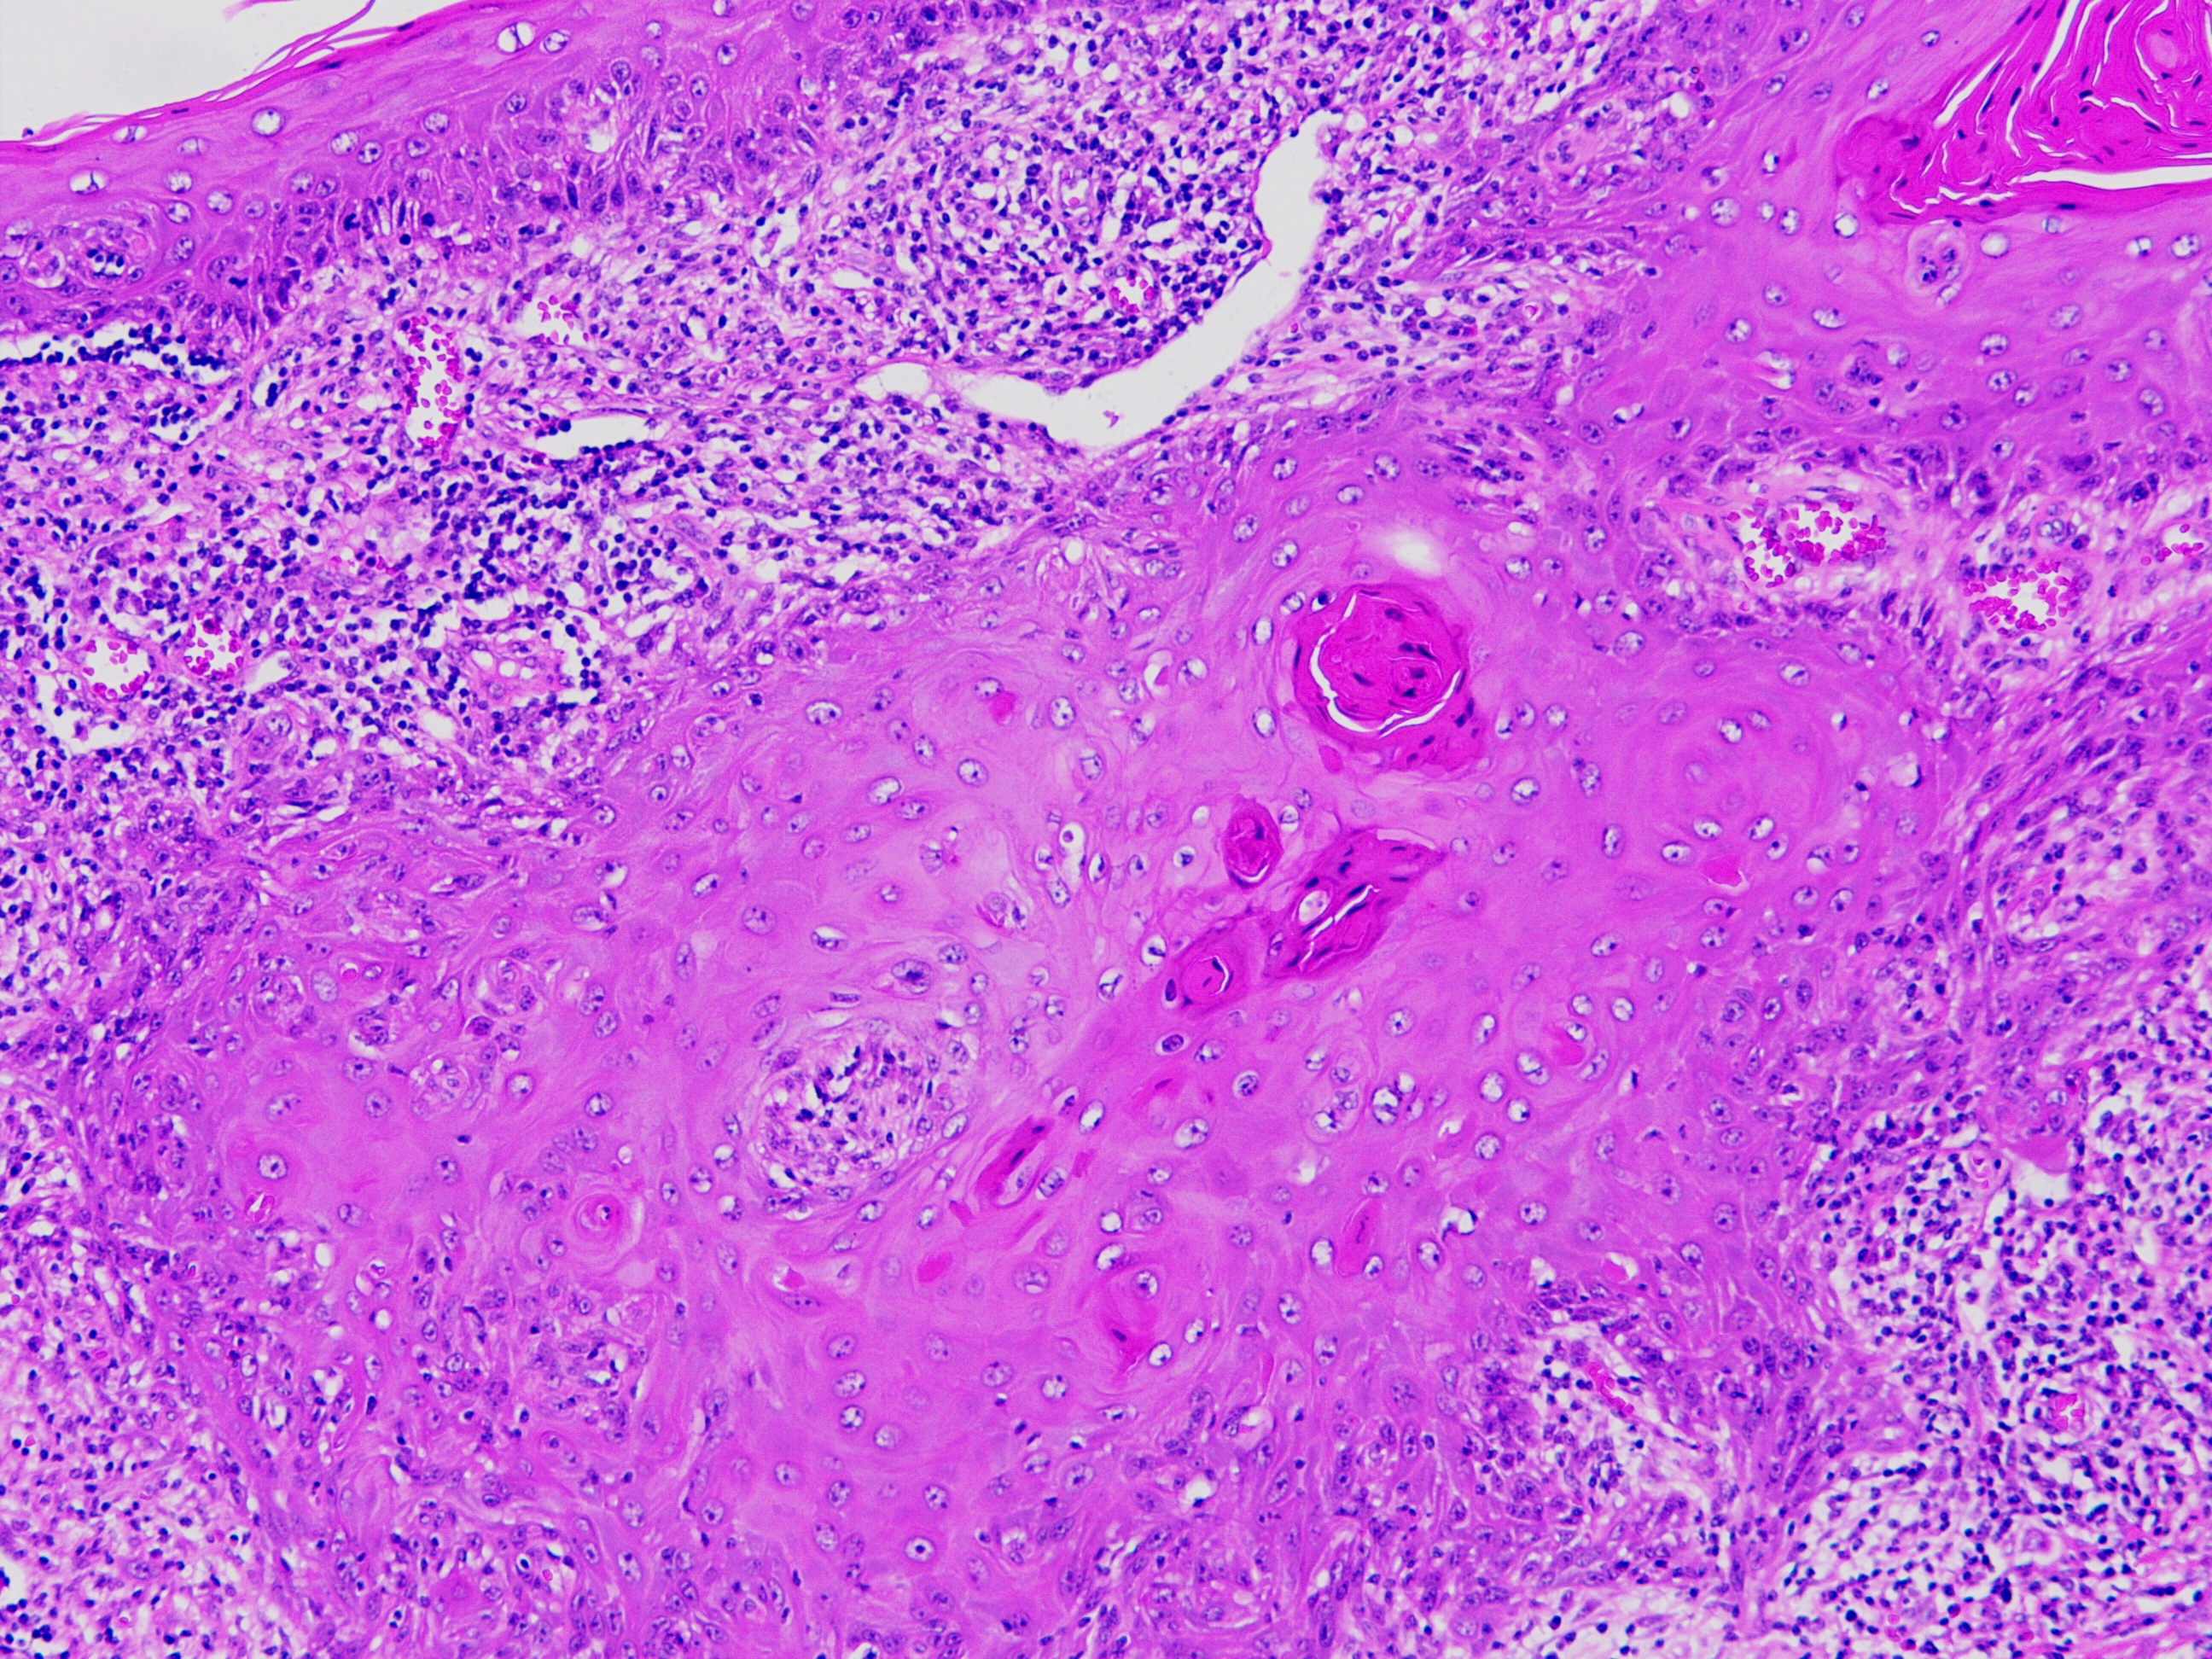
View 1: original magnification ×100.
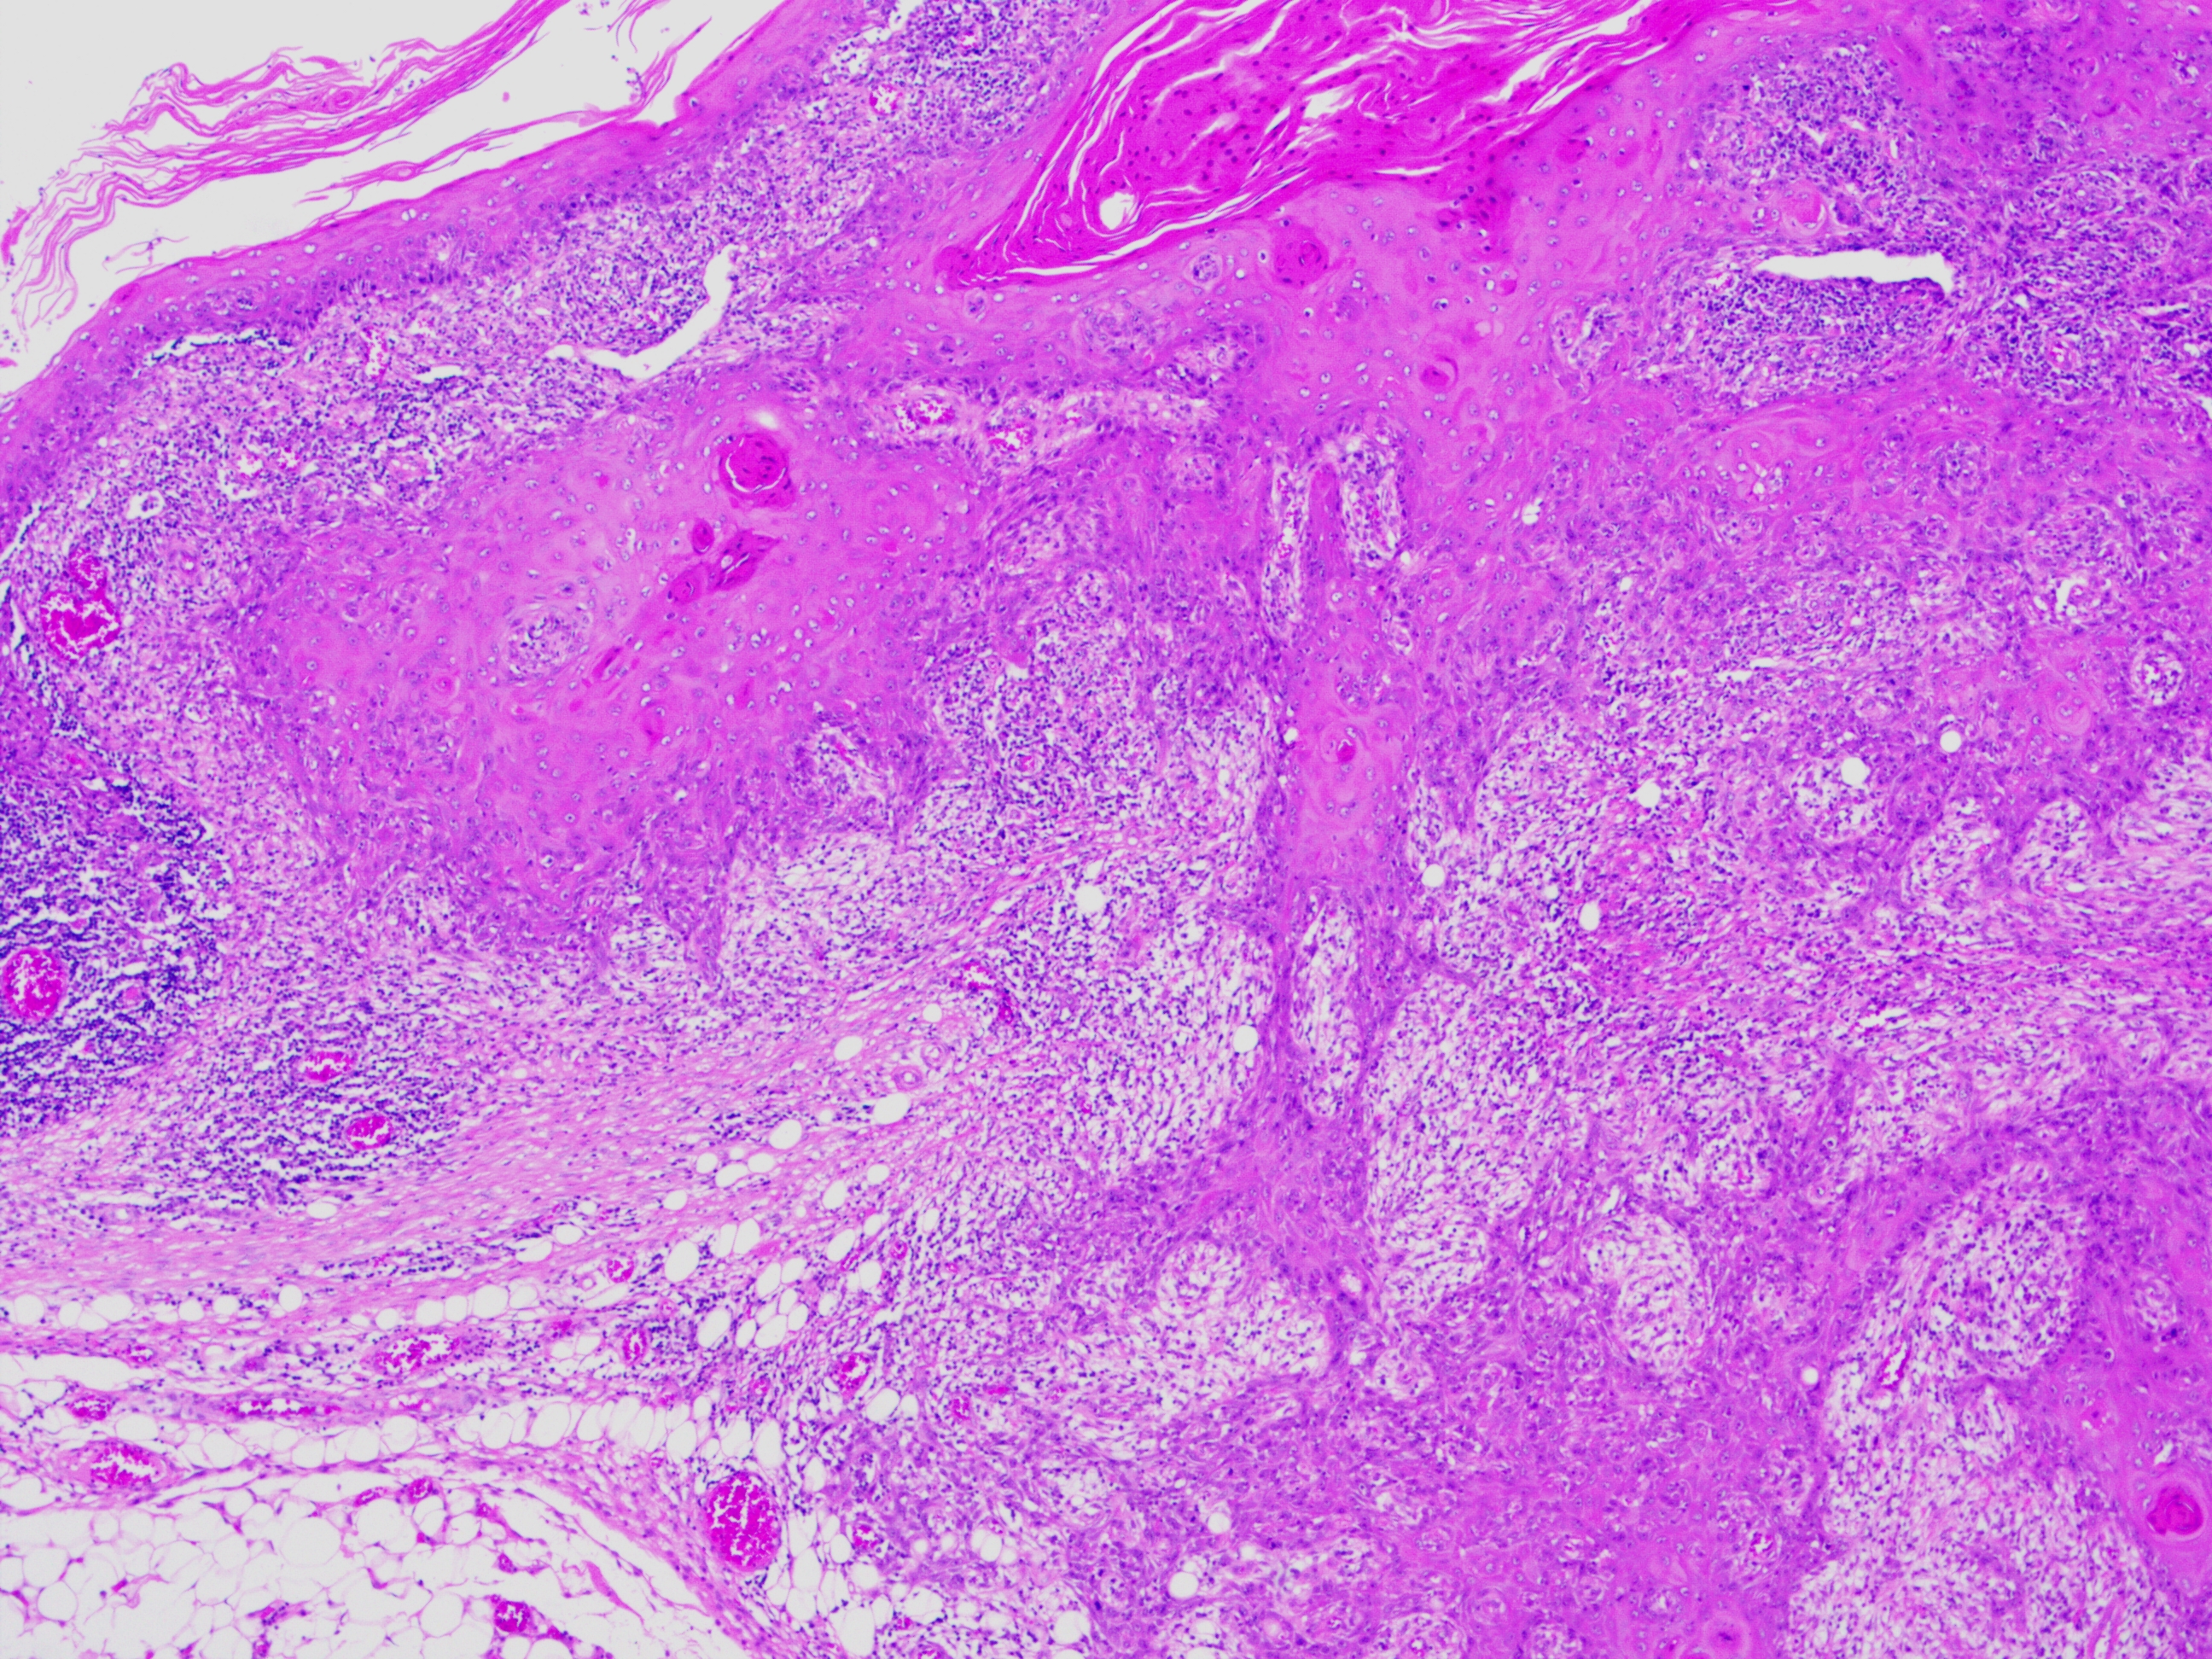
View 2: original magnification ×40.
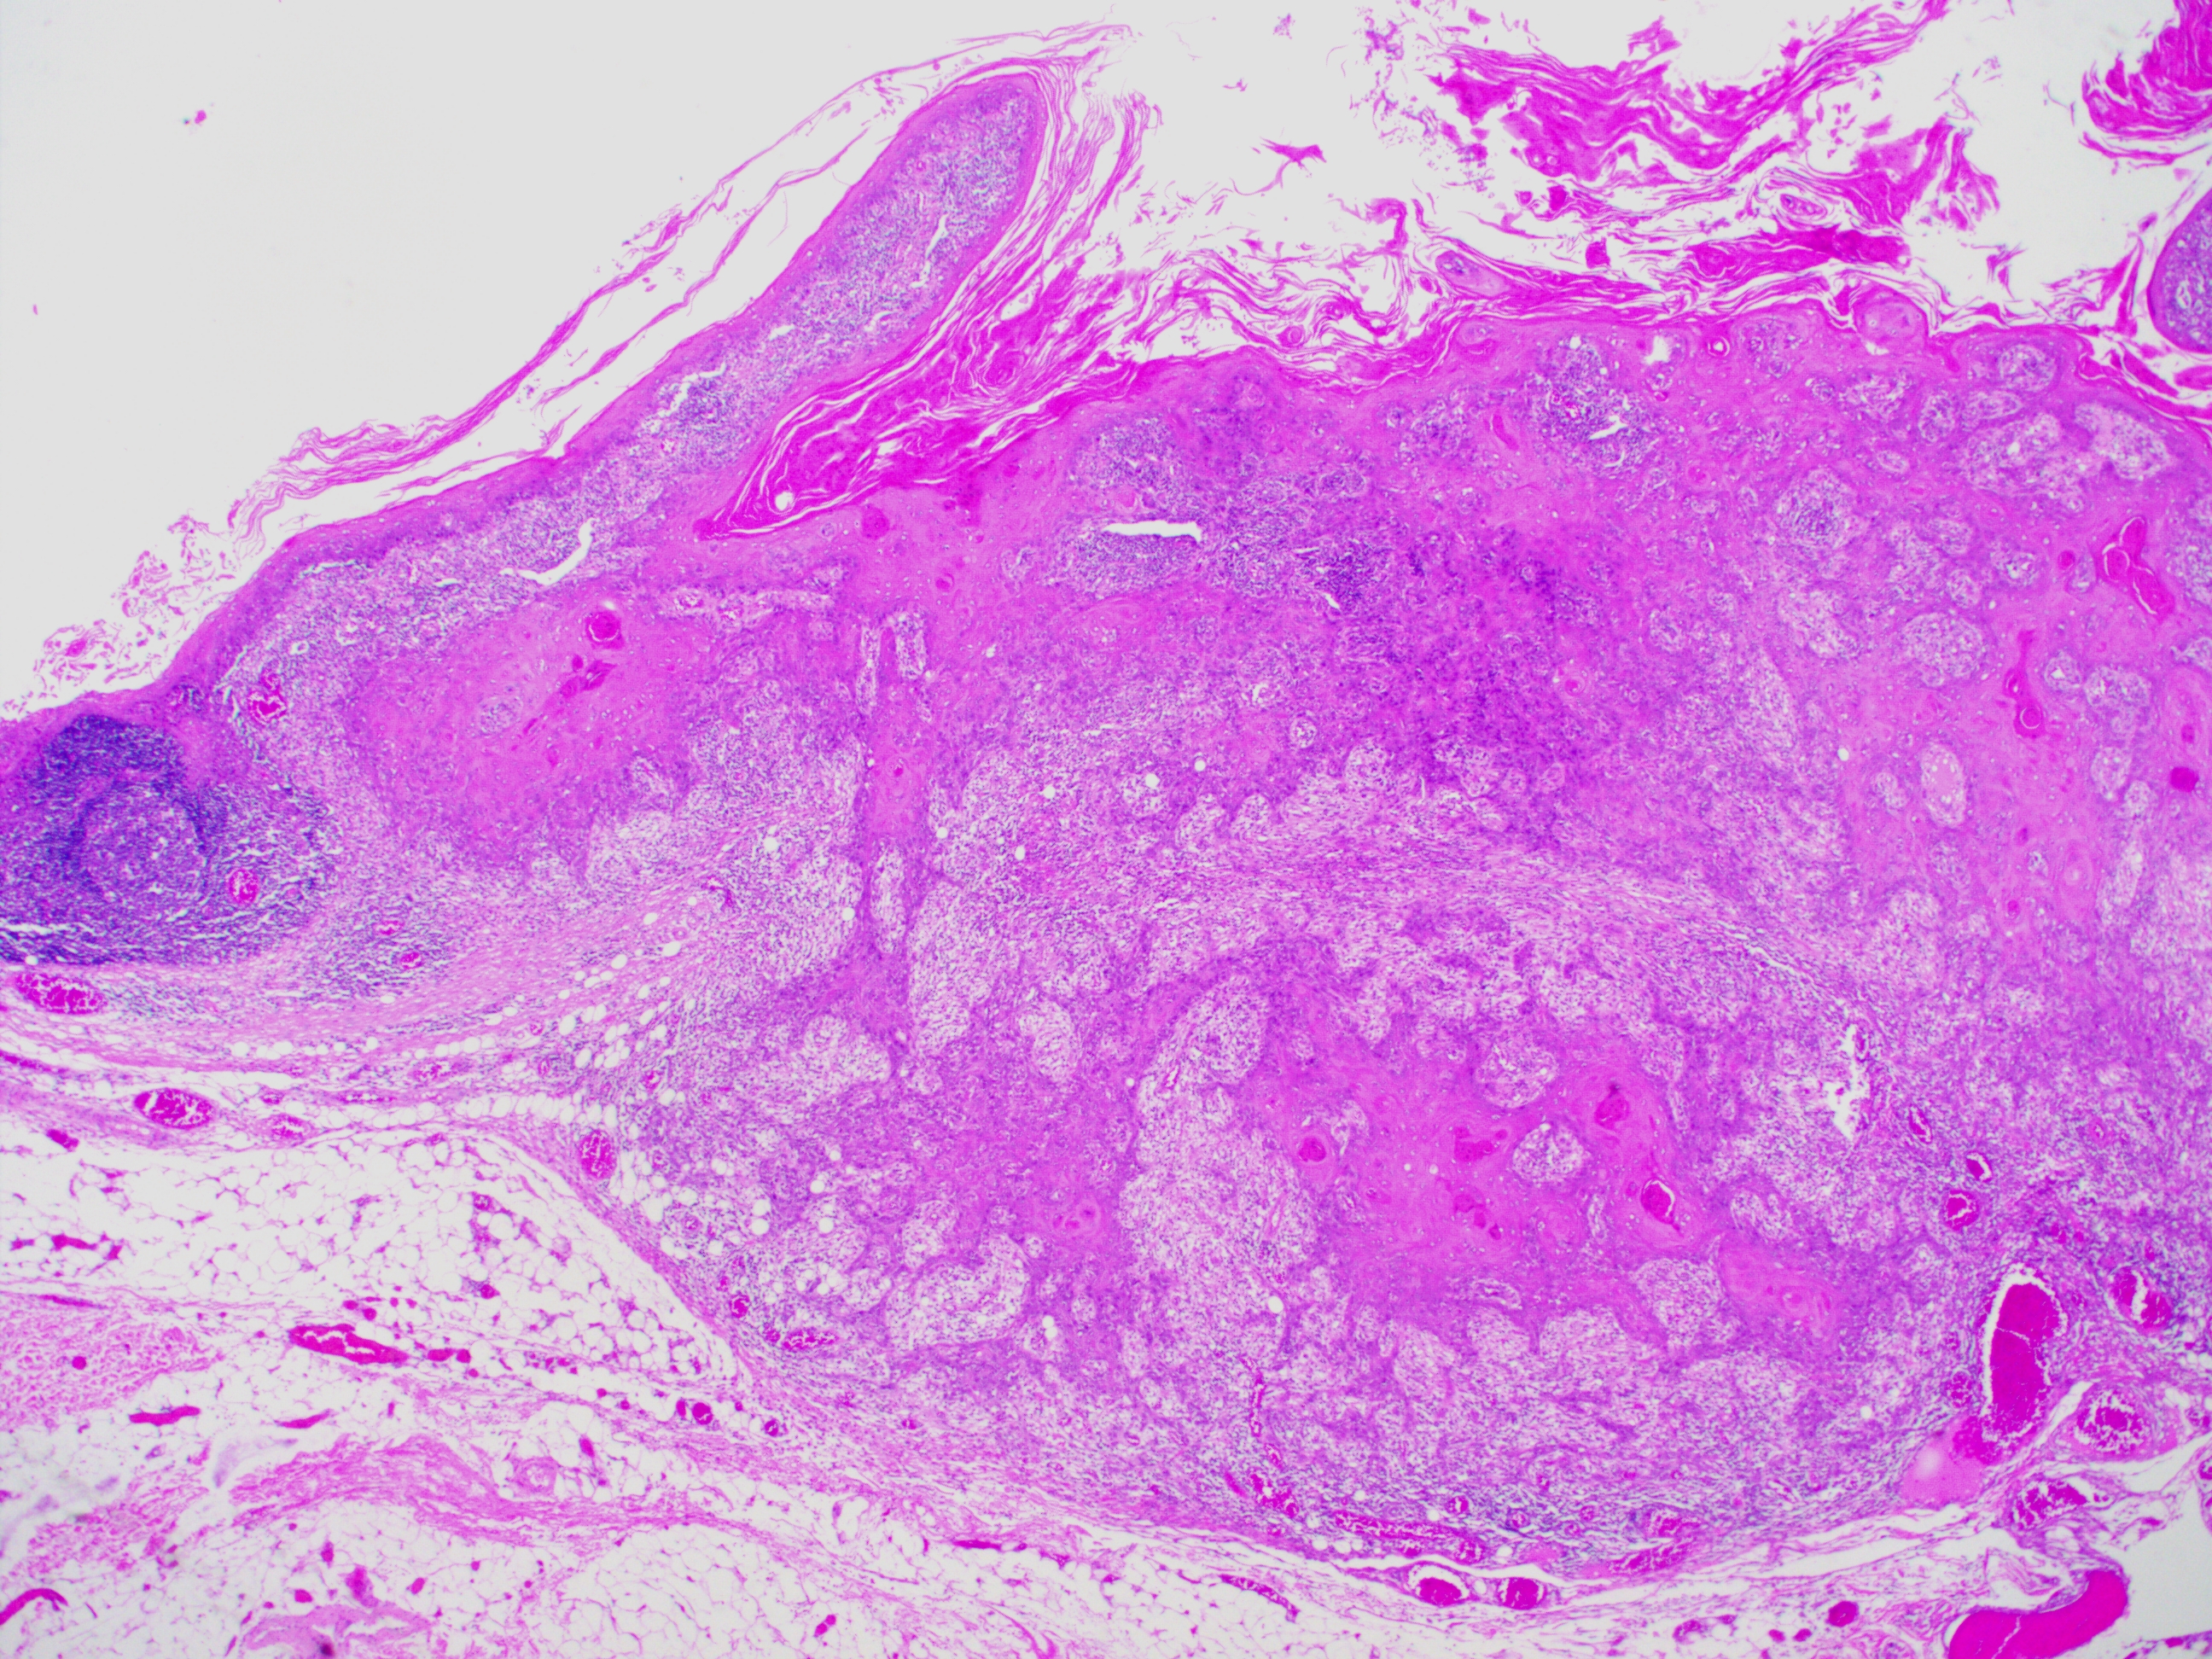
View 3: original magnification ×20.
Hematoxylin and eosin section from the tongue, with the tumor photographed through the microscope.
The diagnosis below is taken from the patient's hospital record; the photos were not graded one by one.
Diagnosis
Well differentiated squamous cell carcinoma of the tongue.